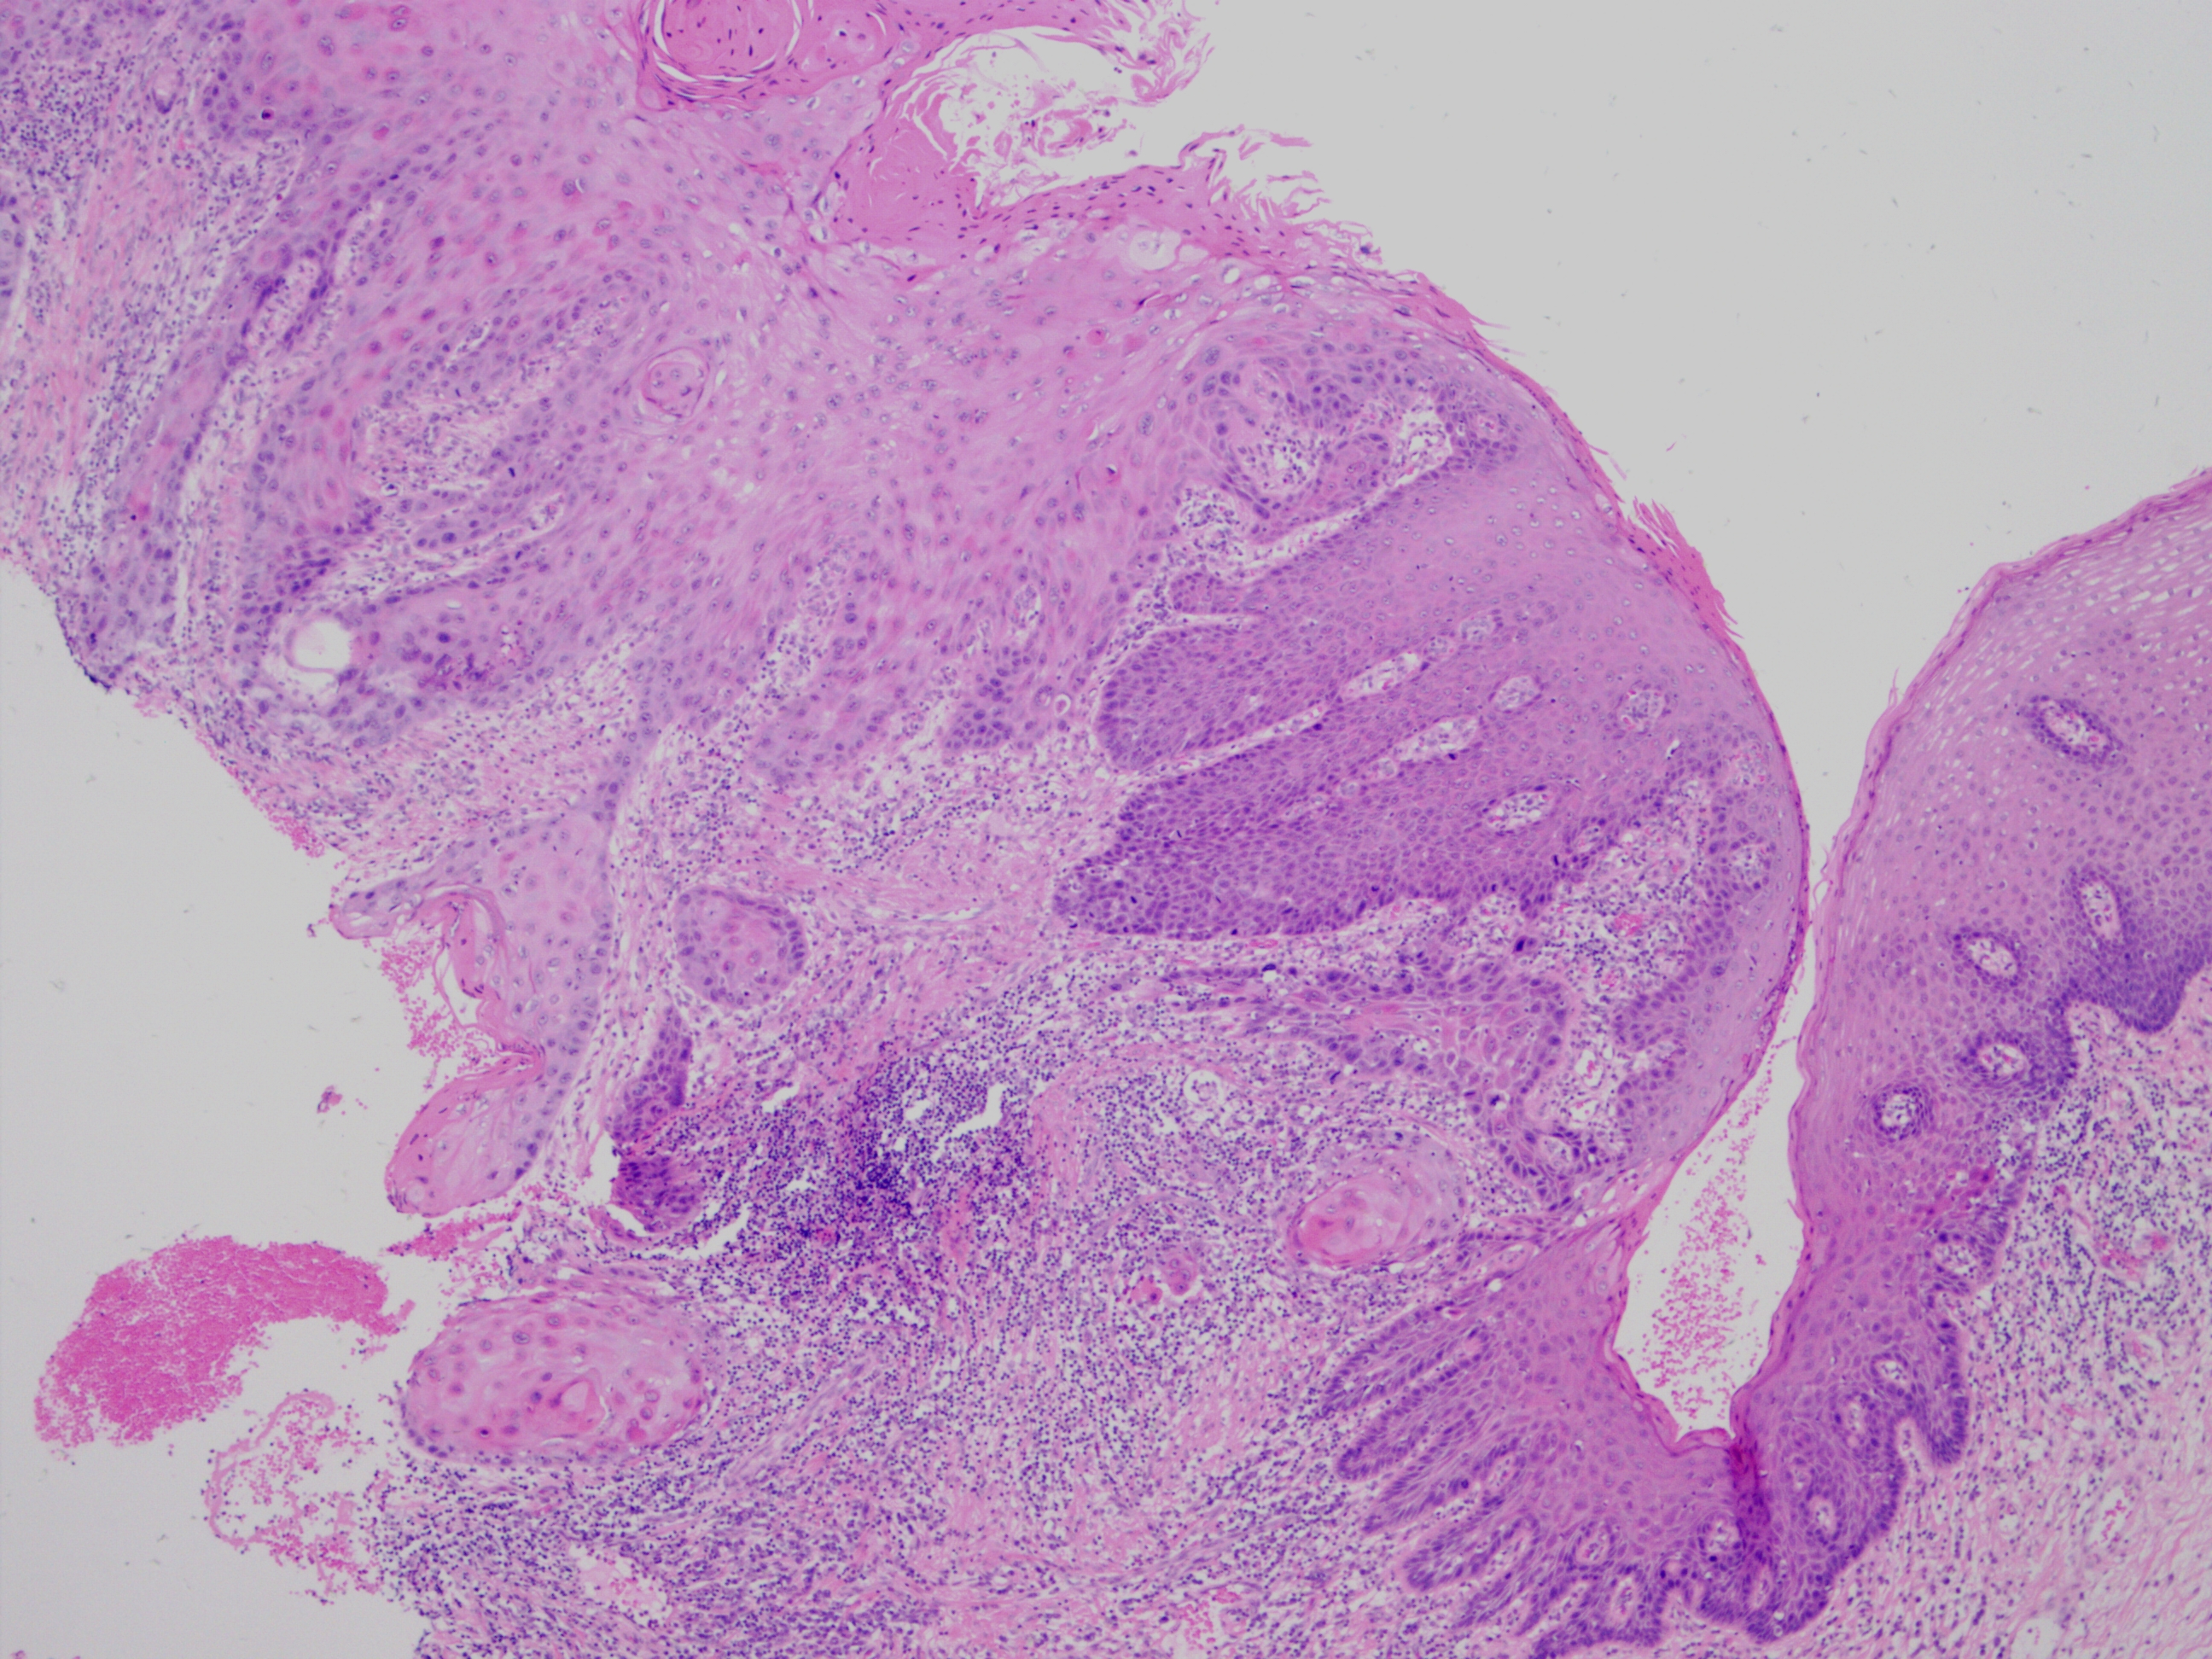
Image 1: H&E stain, original magnification x40.
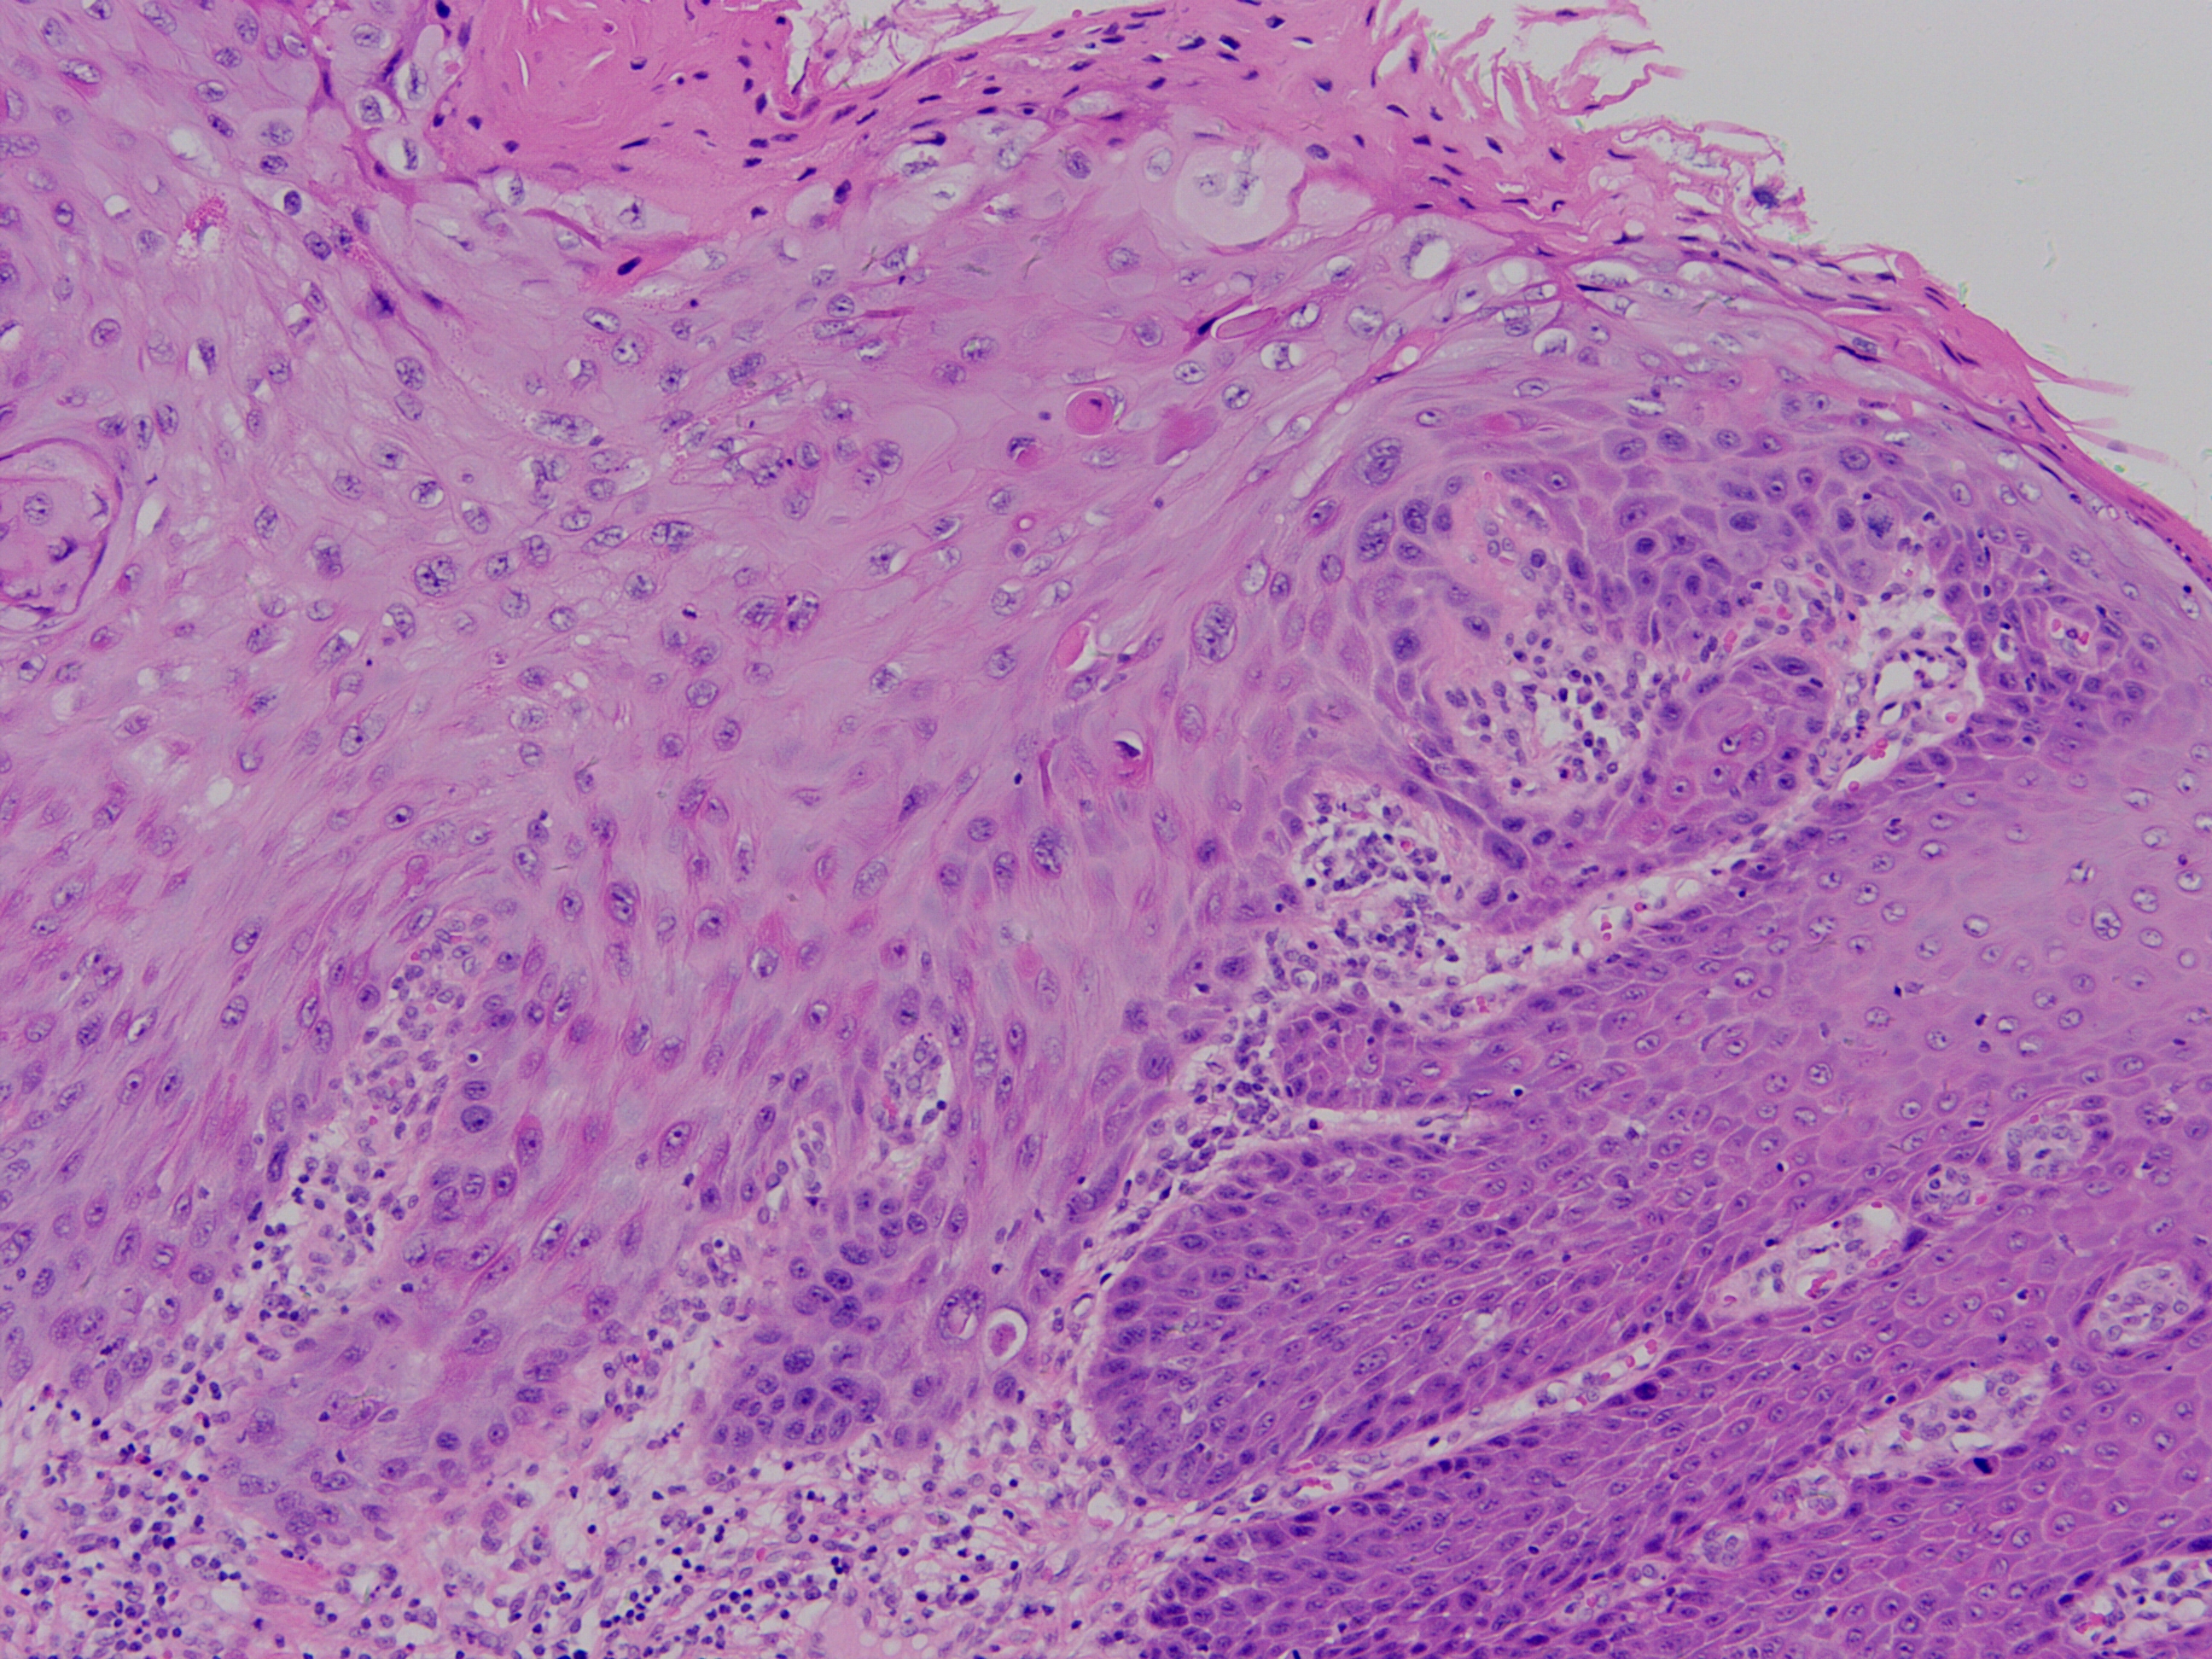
Image 2: H&E stain, original magnification x100.
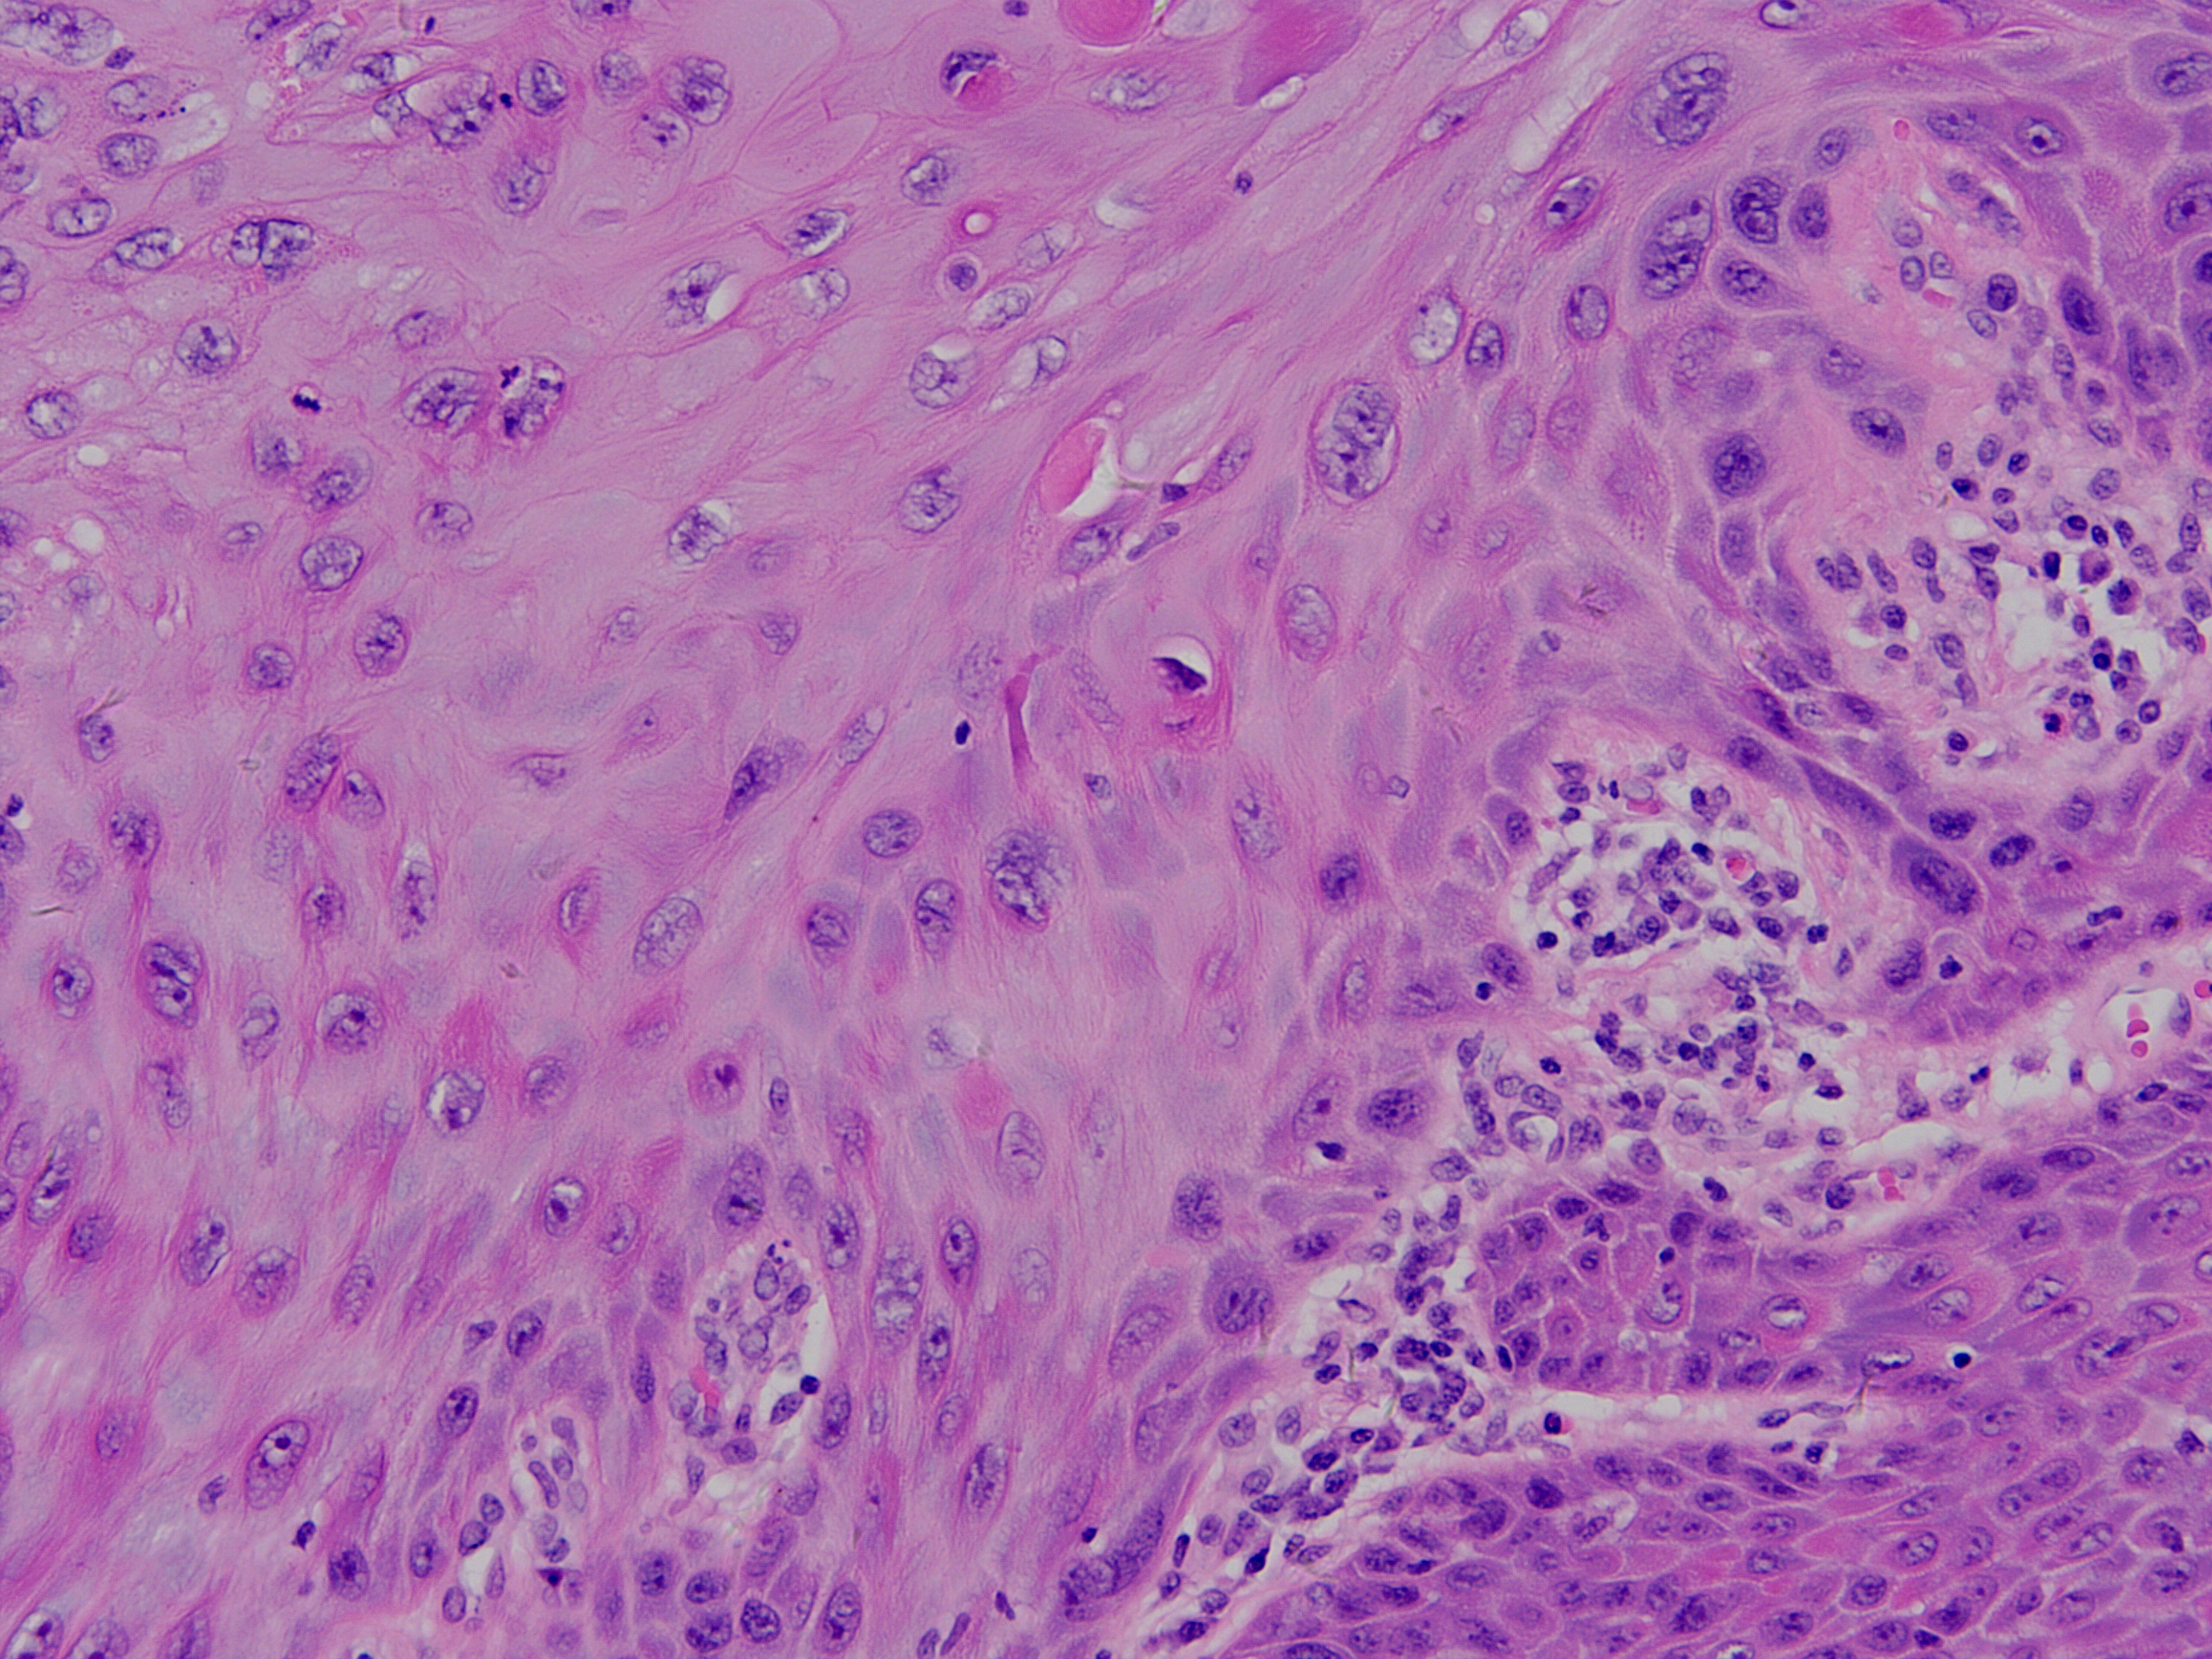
Image 3: H&E stain, original magnification x200.
Three views of one area: a lesion removed from the tongue, stained with H&E, showing the tumor.
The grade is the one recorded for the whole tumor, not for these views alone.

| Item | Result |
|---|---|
| Diagnosis | oral squamous cell carcinoma |
| Tumor differentiation | well differentiated |